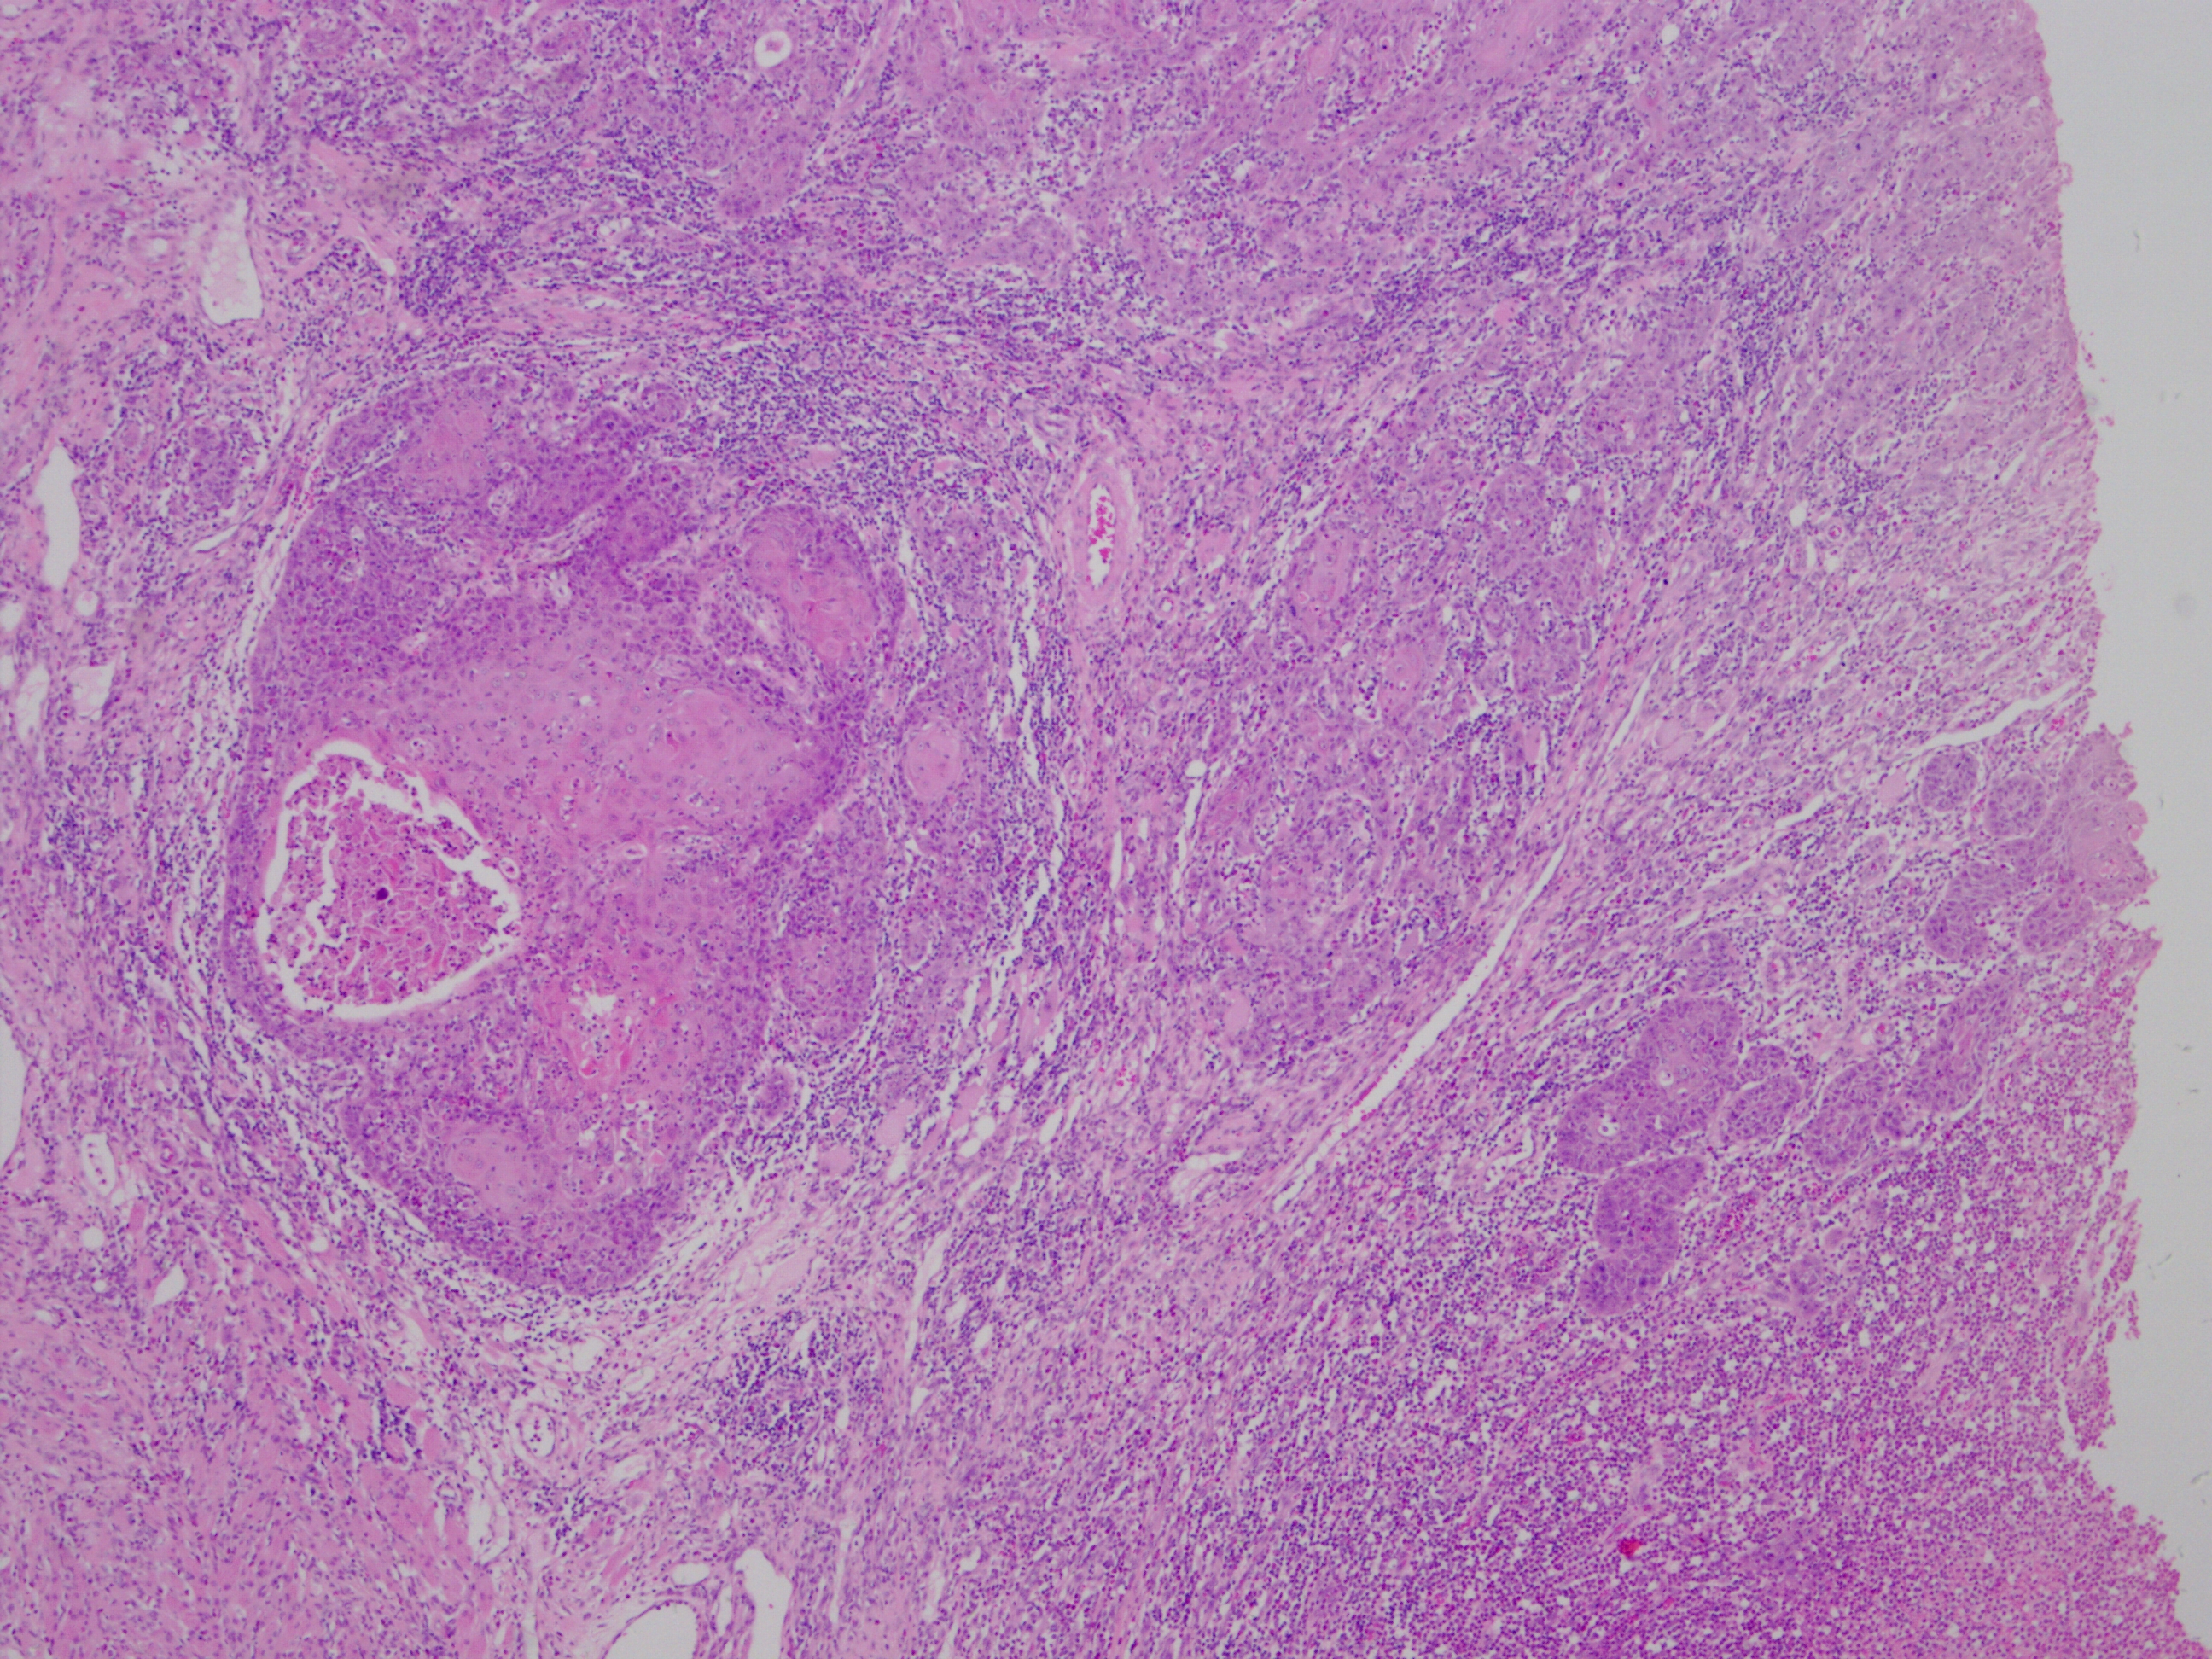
Figure 1. H&E, 4× objective.
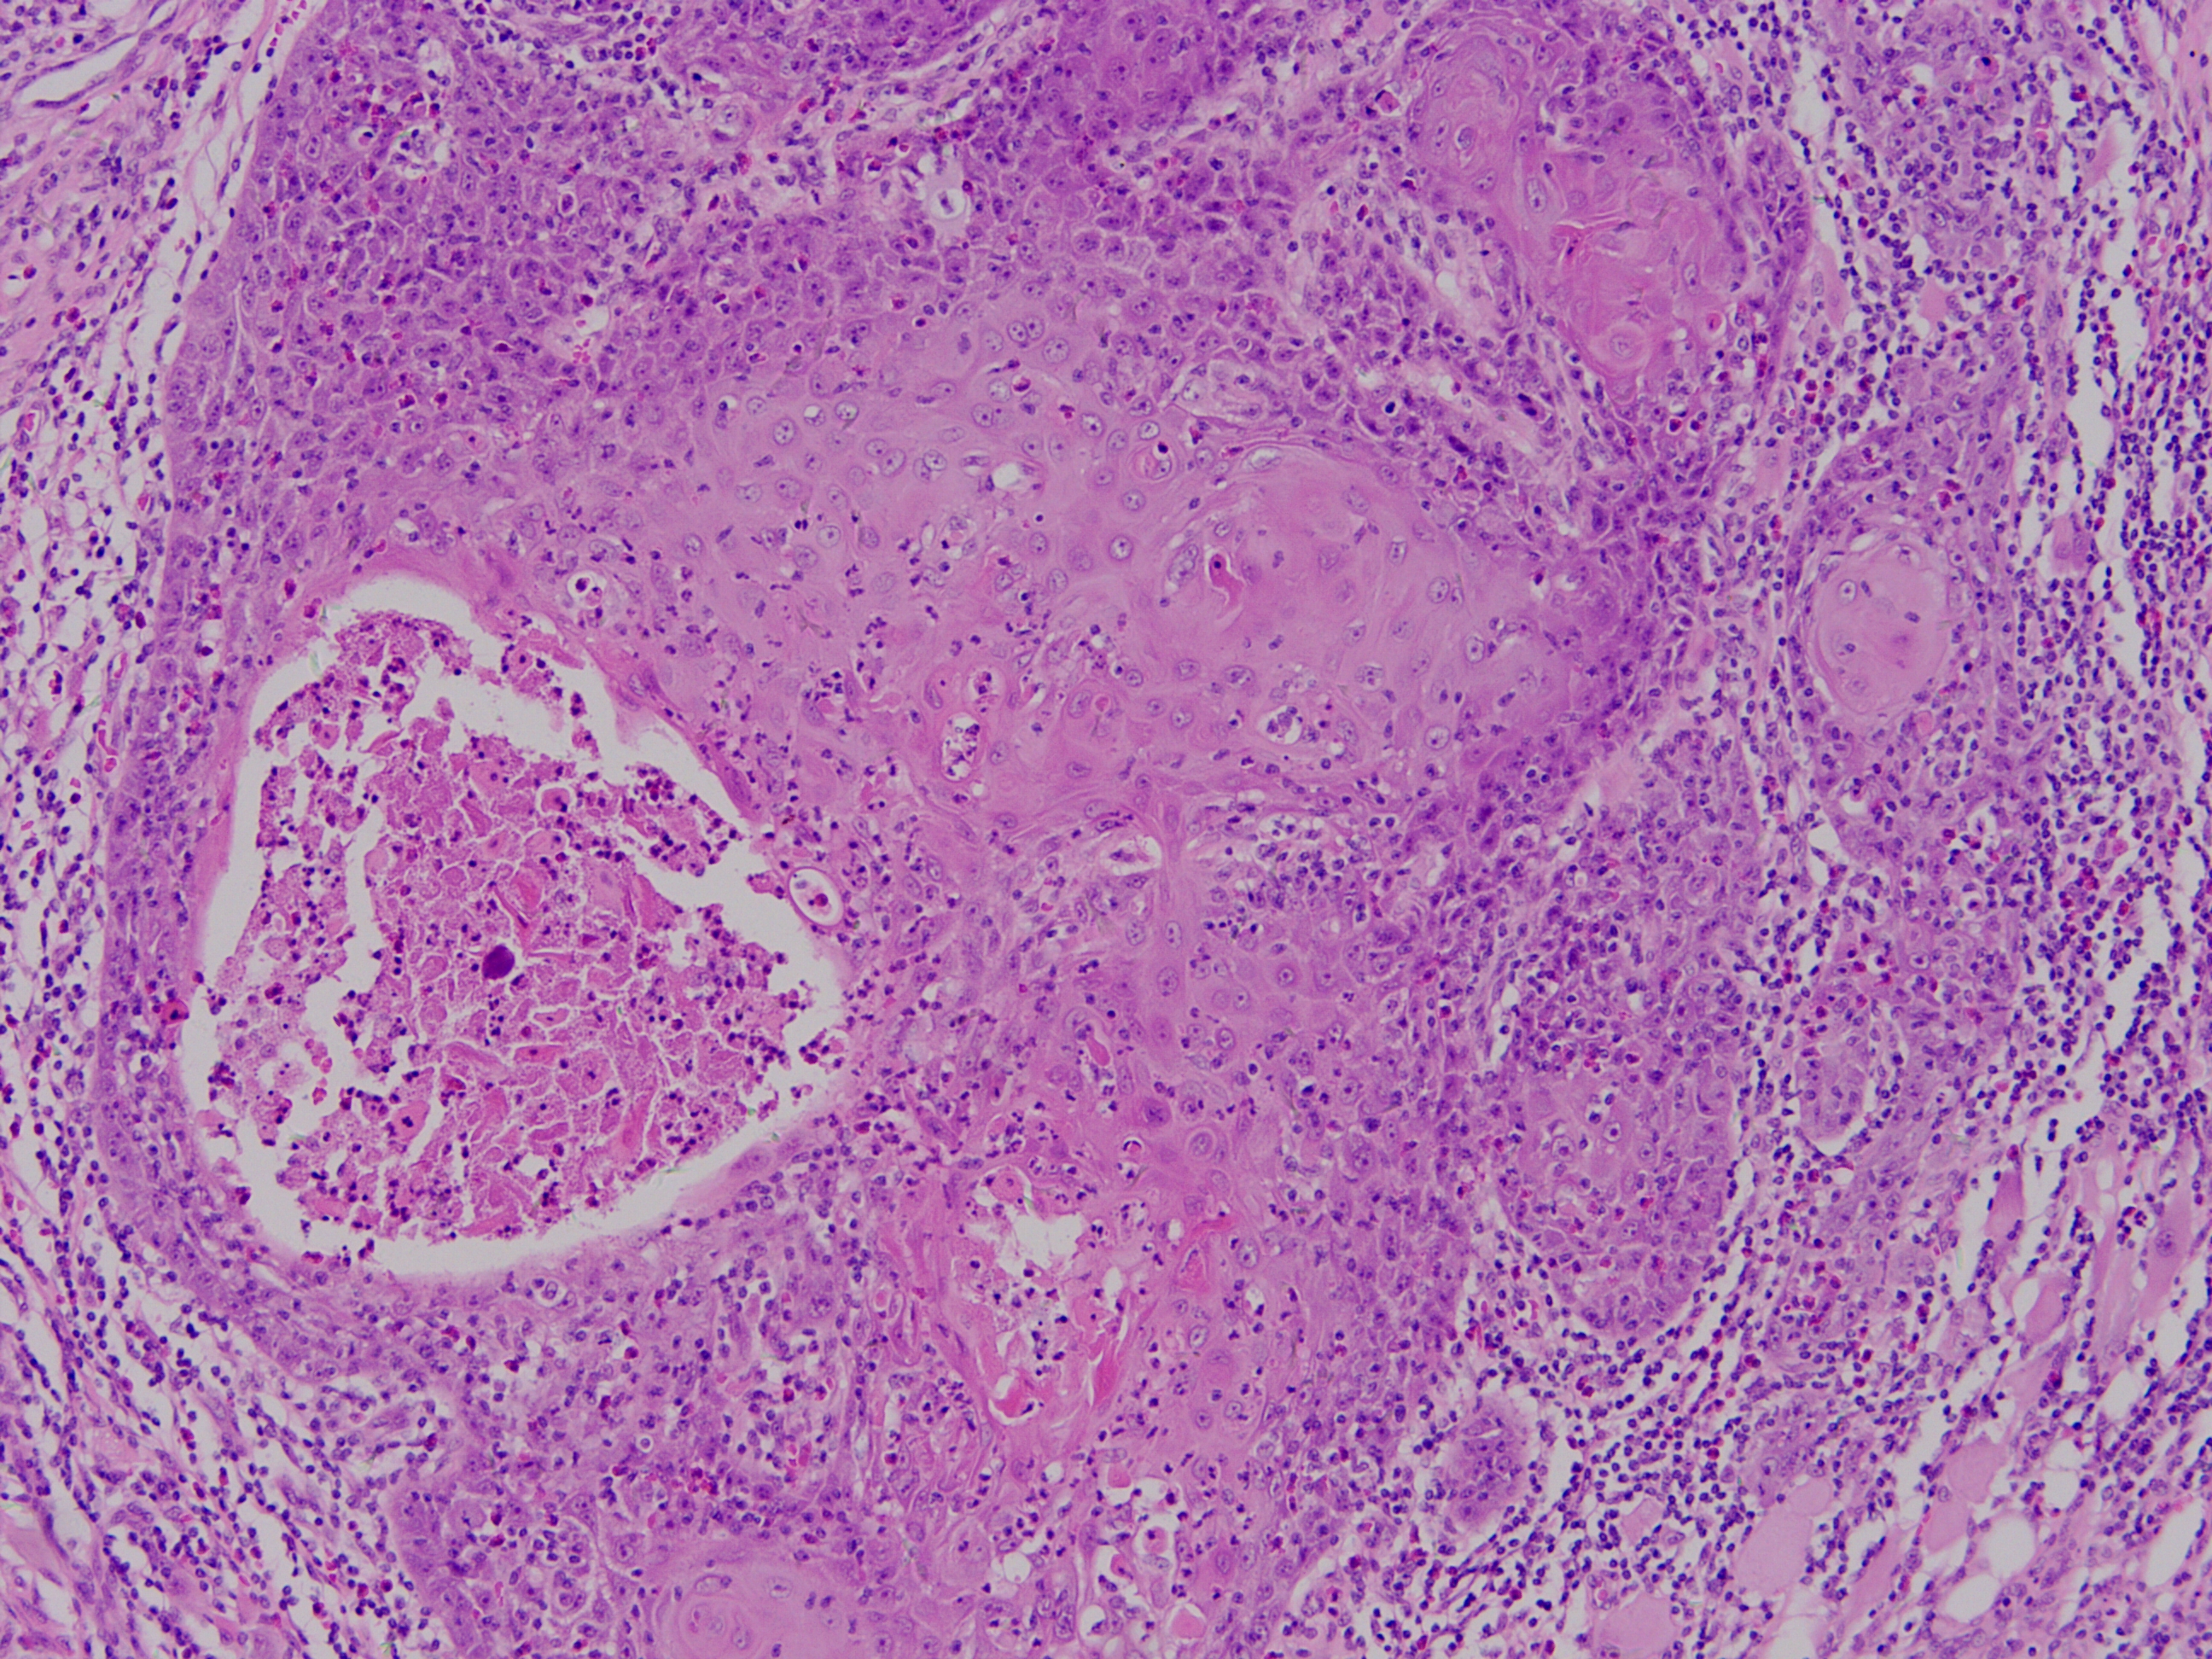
Figure 2. H&E, 10× objective.
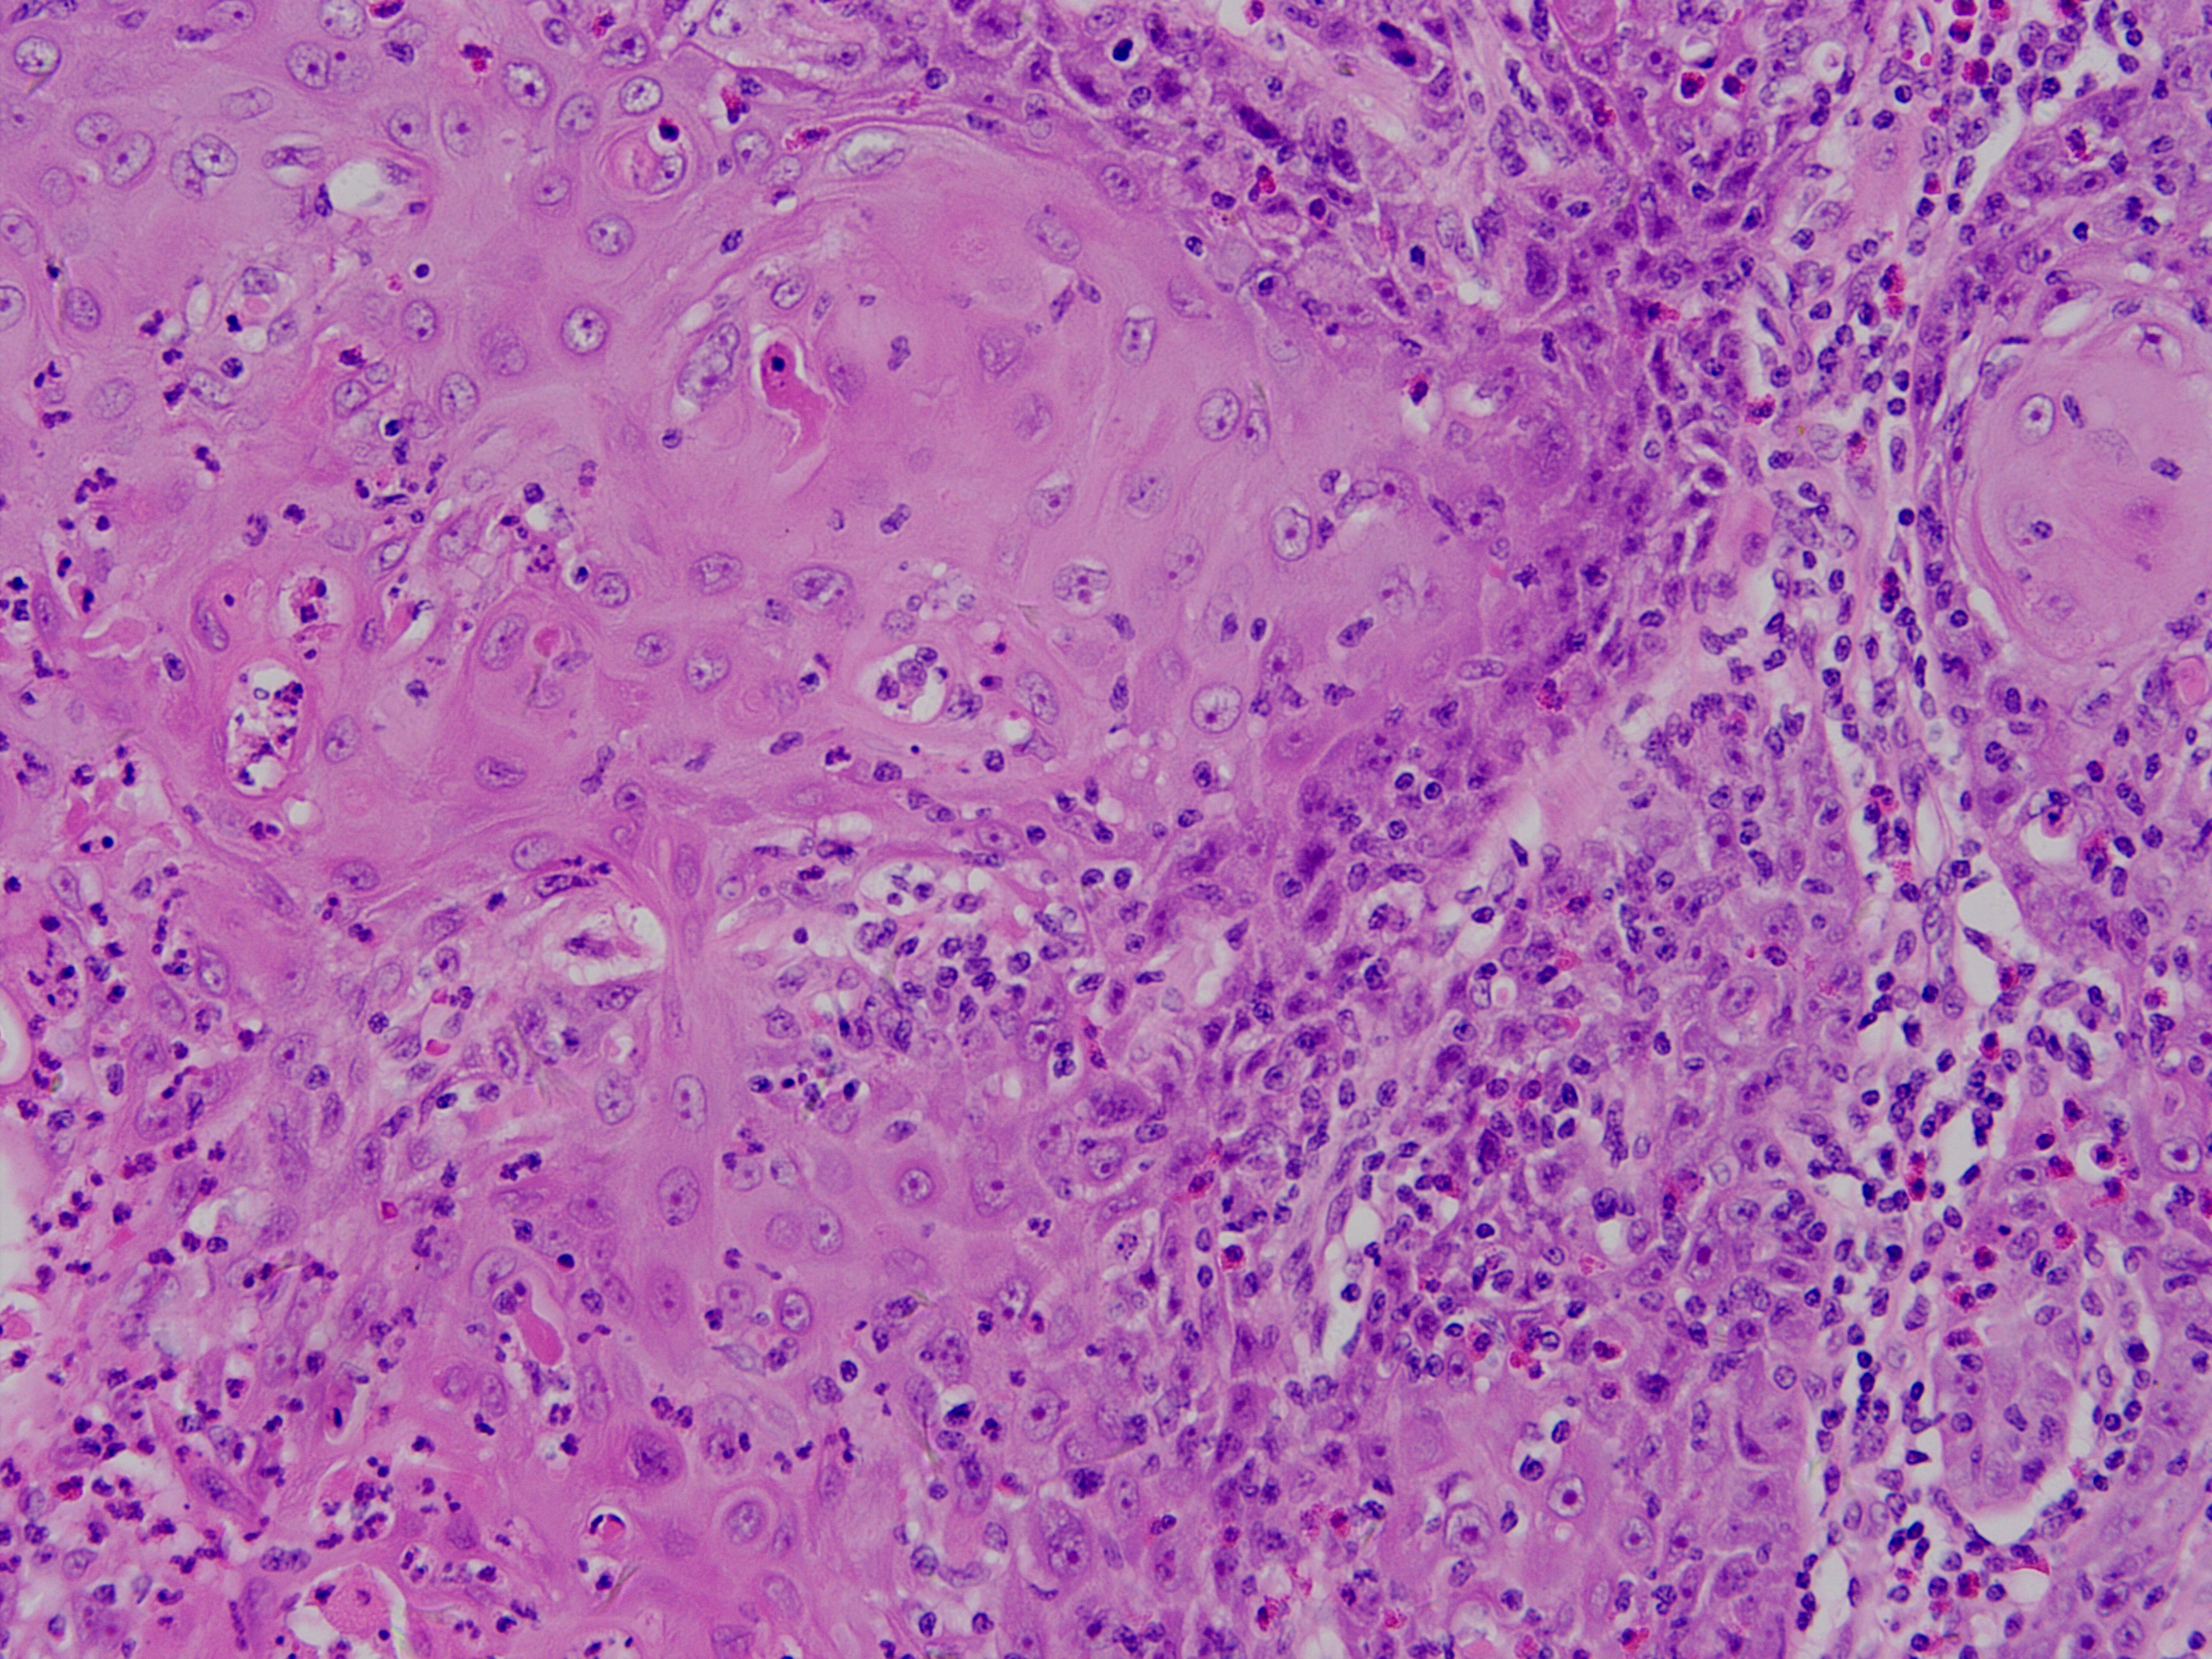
Figure 3. H&E, 20× objective.
H&E-stained tissue from a patient who had surgery for a lesion of the tongue. The photos show the core of the tumor.
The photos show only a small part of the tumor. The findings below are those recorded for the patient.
The diagnosis is well differentiated oral squamous cell carcinoma. No evidence of vascular invasion, perineural invasion (PNI) or lymph node metastasis is recorded. The resection margin was clear of tumor.